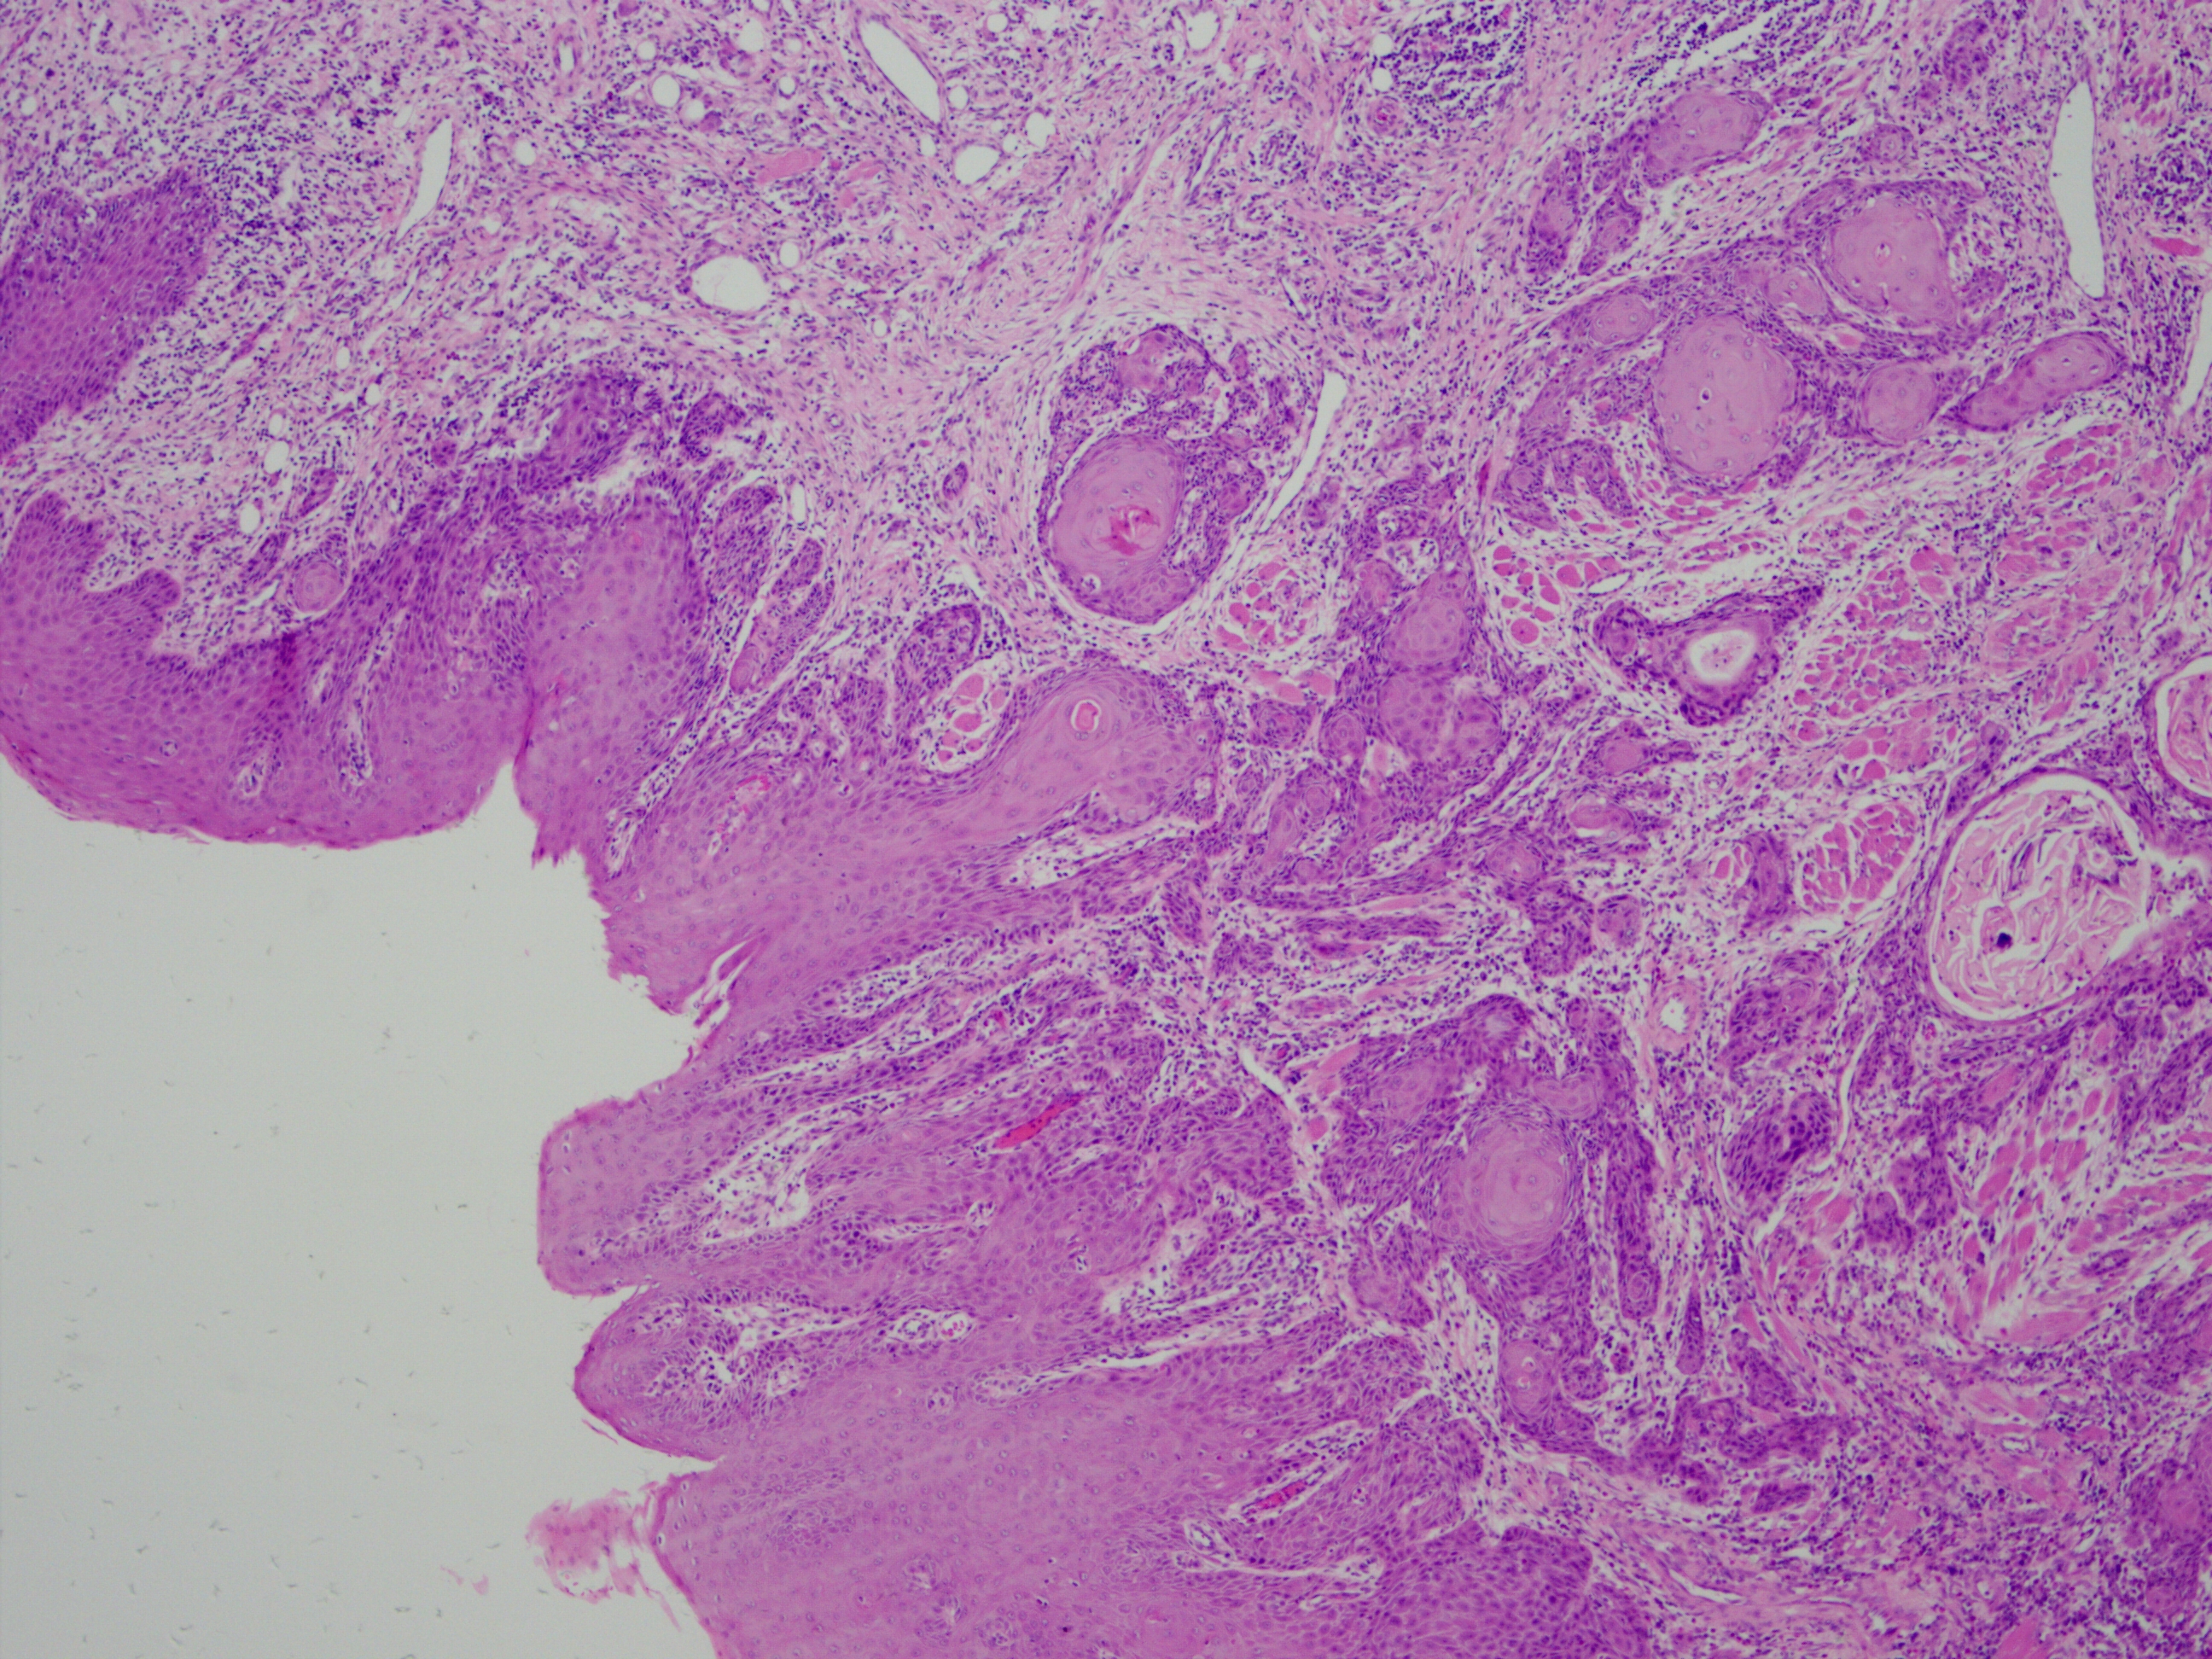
Figure 1. H&E, total magnification 40×.
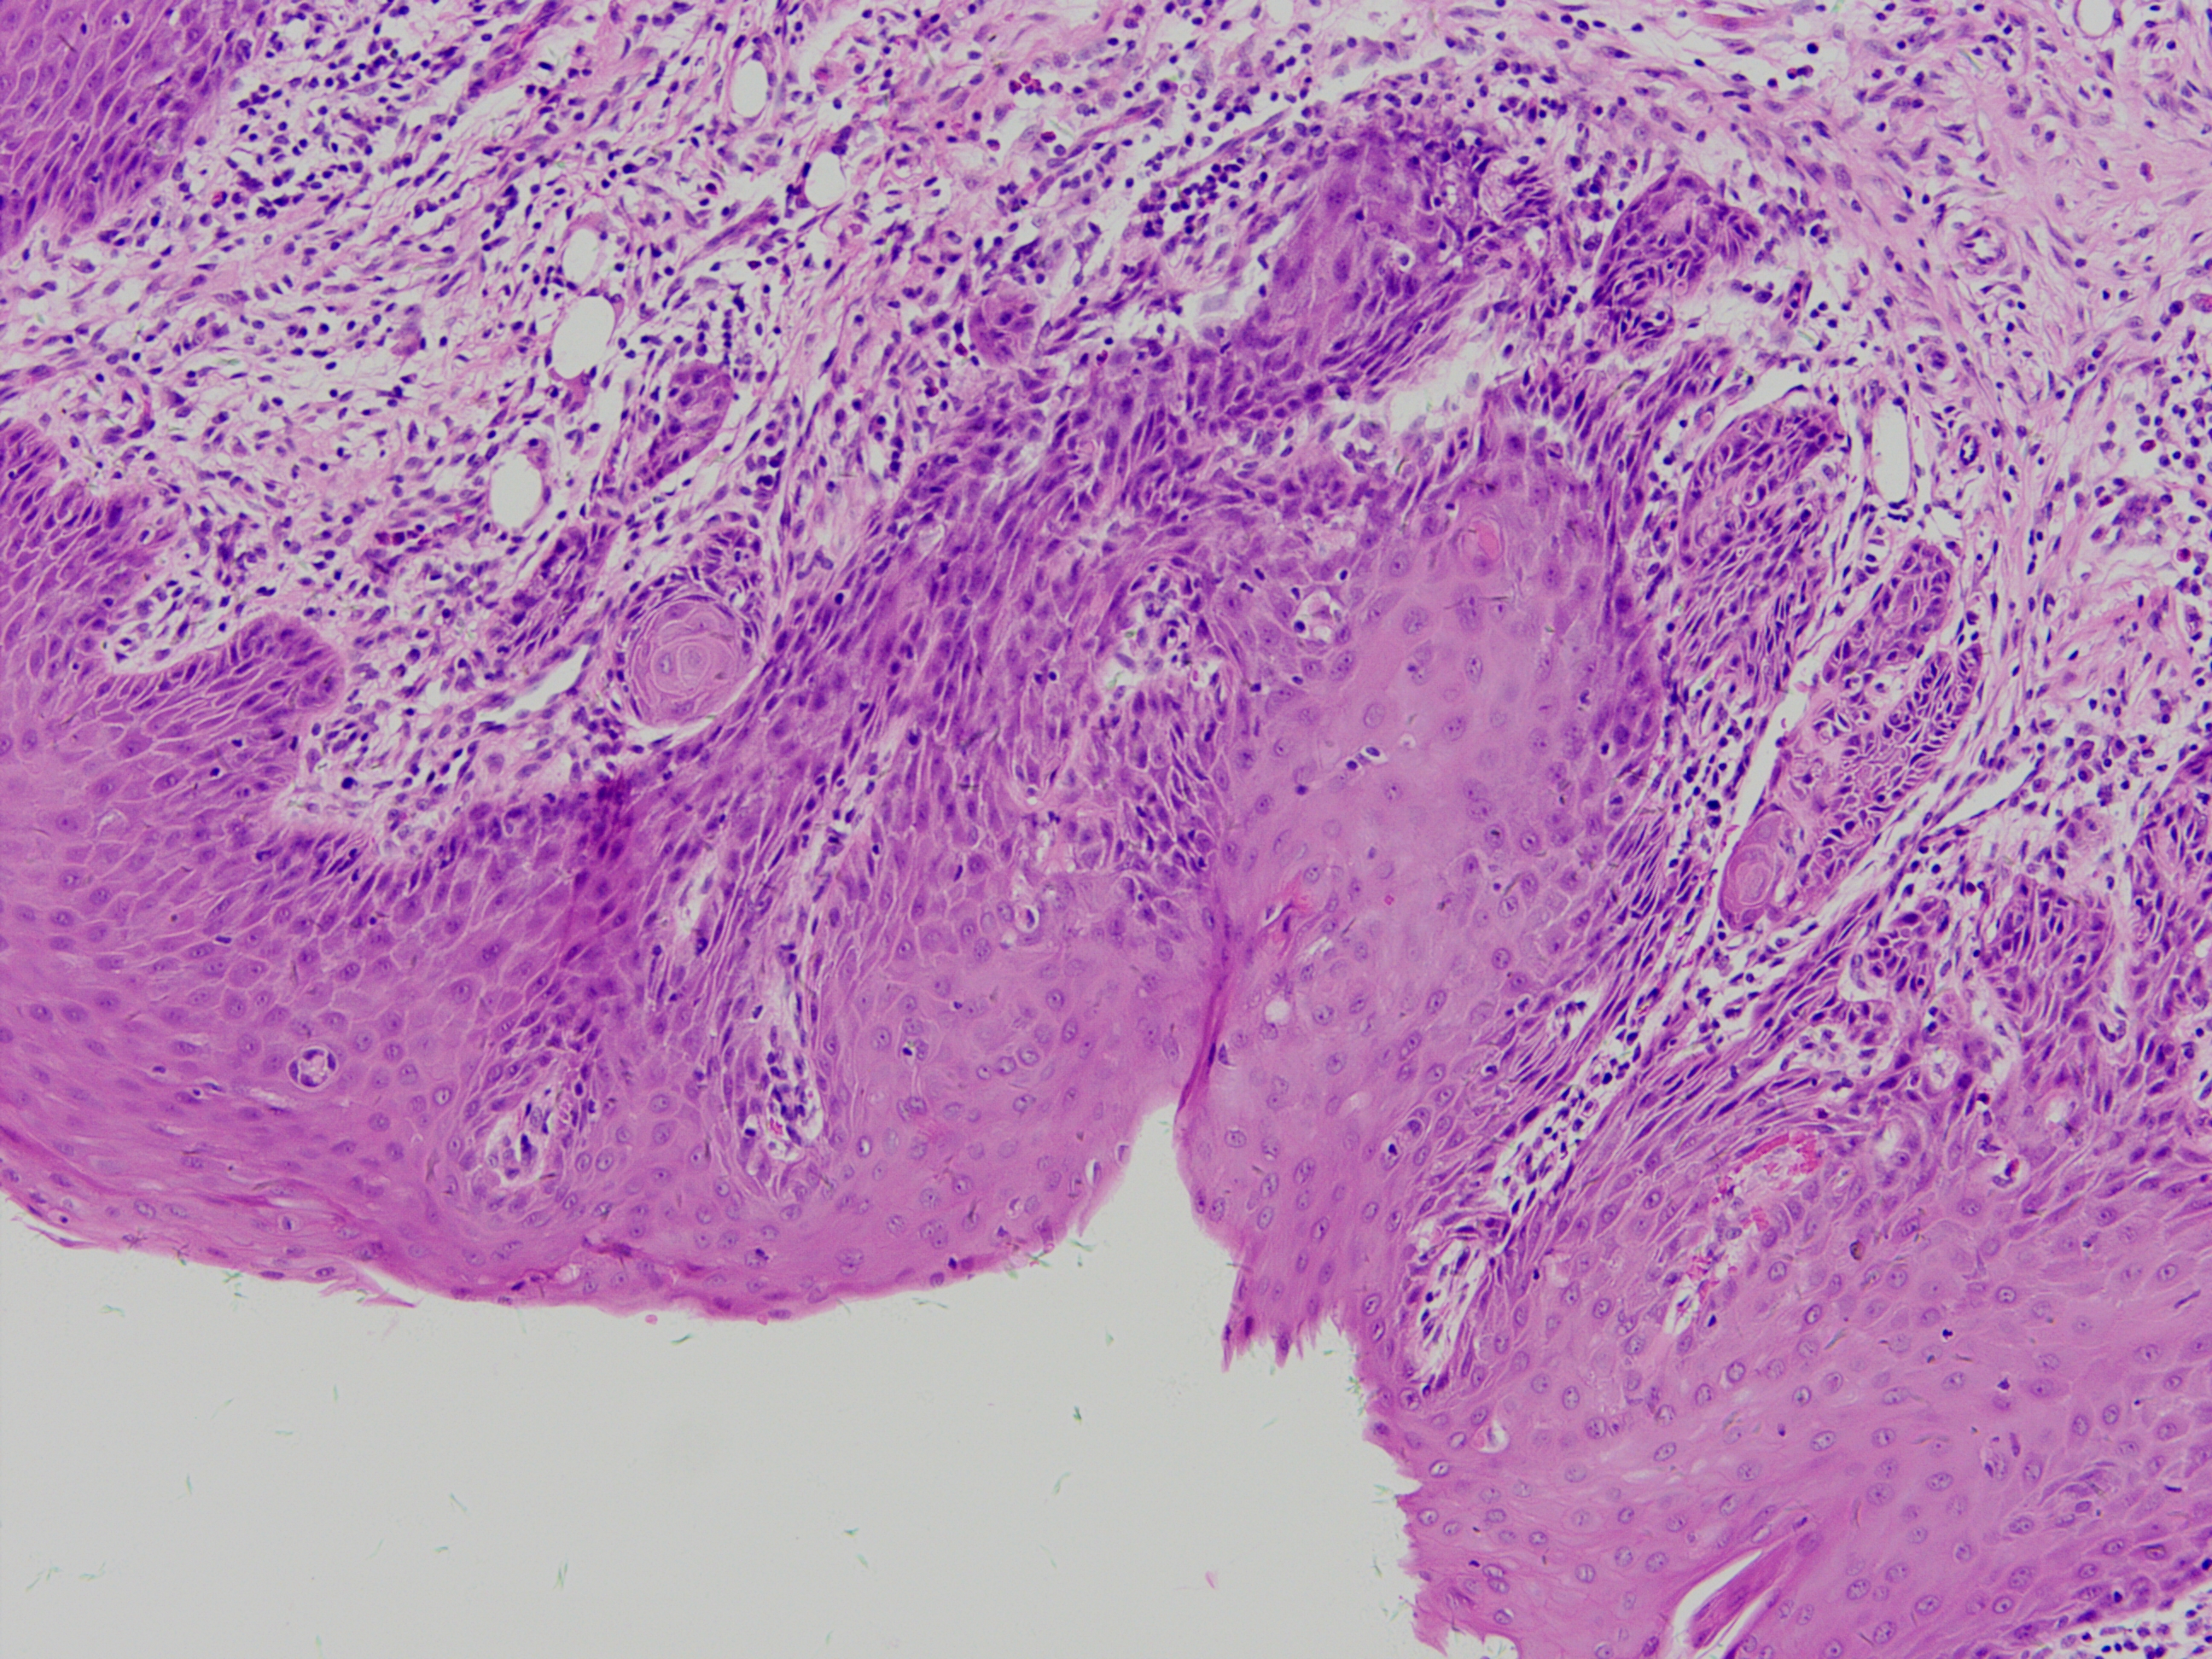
Figure 2. H&E, total magnification 100×.
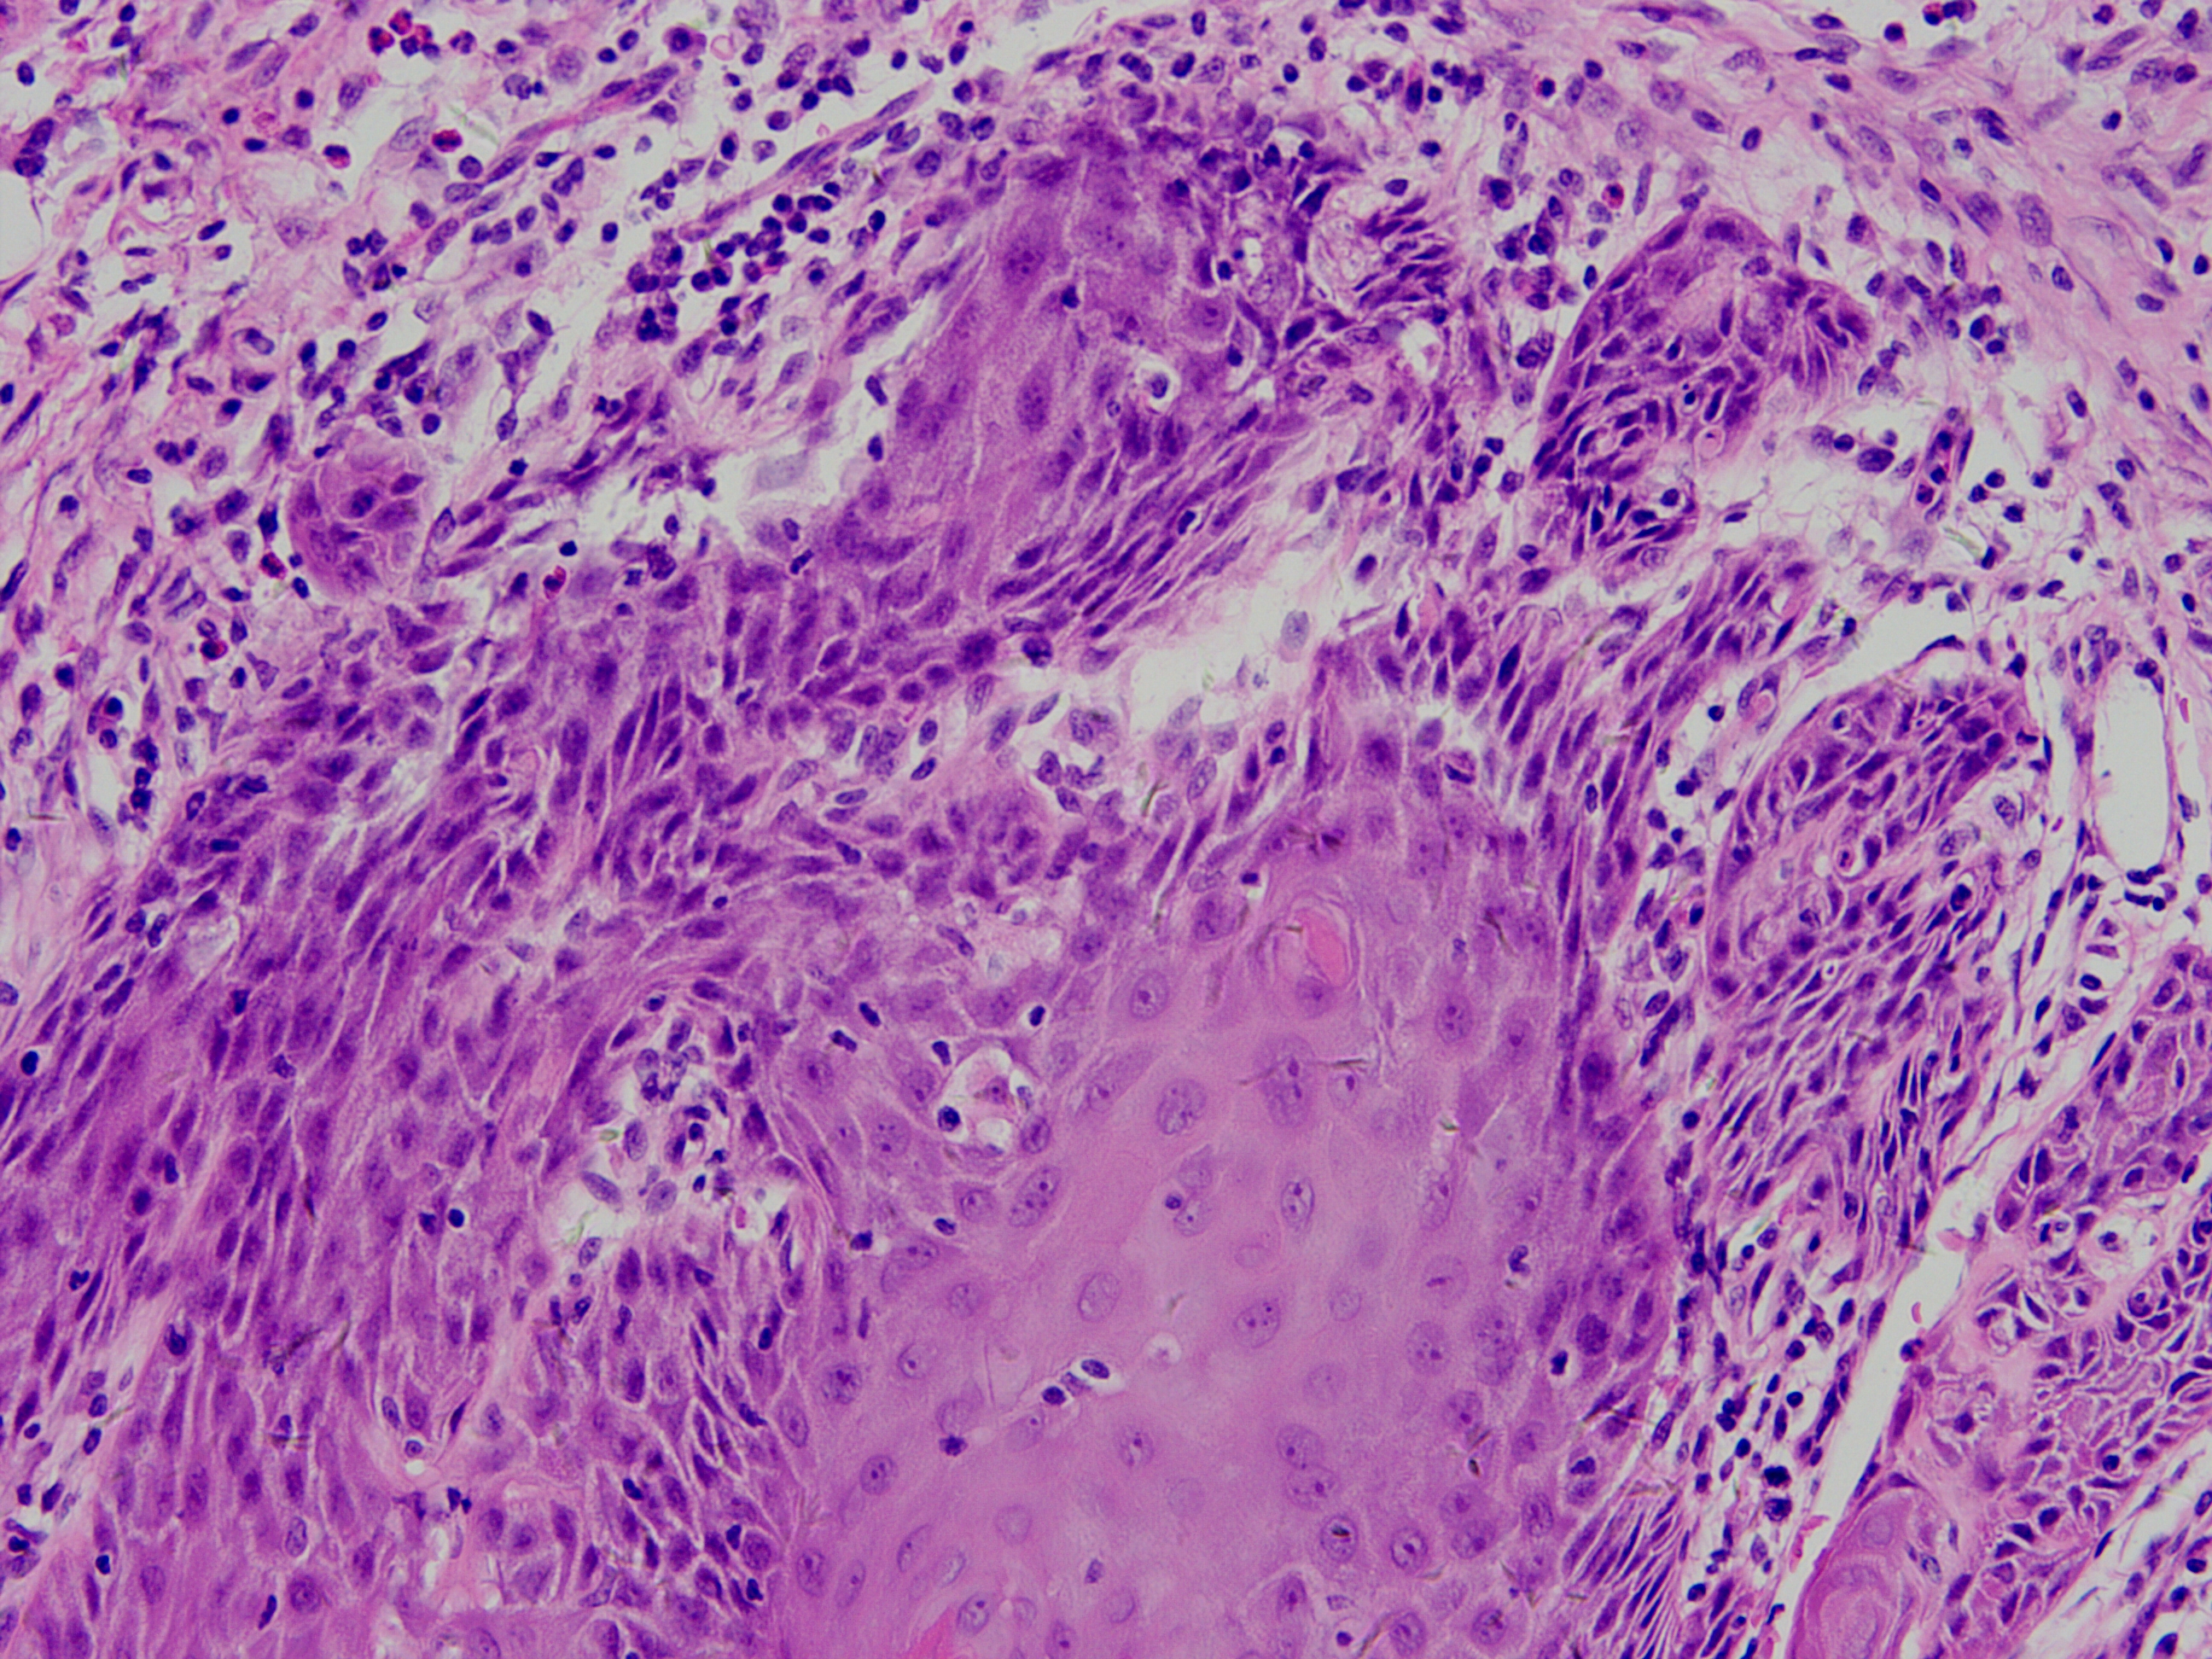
Figure 3. H&E, total magnification 200×.
Three microscope photos: a lesion removed from the tongue, stained with H&E, showing the tumor.
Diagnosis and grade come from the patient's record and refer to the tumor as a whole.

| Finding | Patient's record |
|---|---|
| Diagnosis | oral squamous cell carcinoma |
| Differentiation | moderately differentiated |